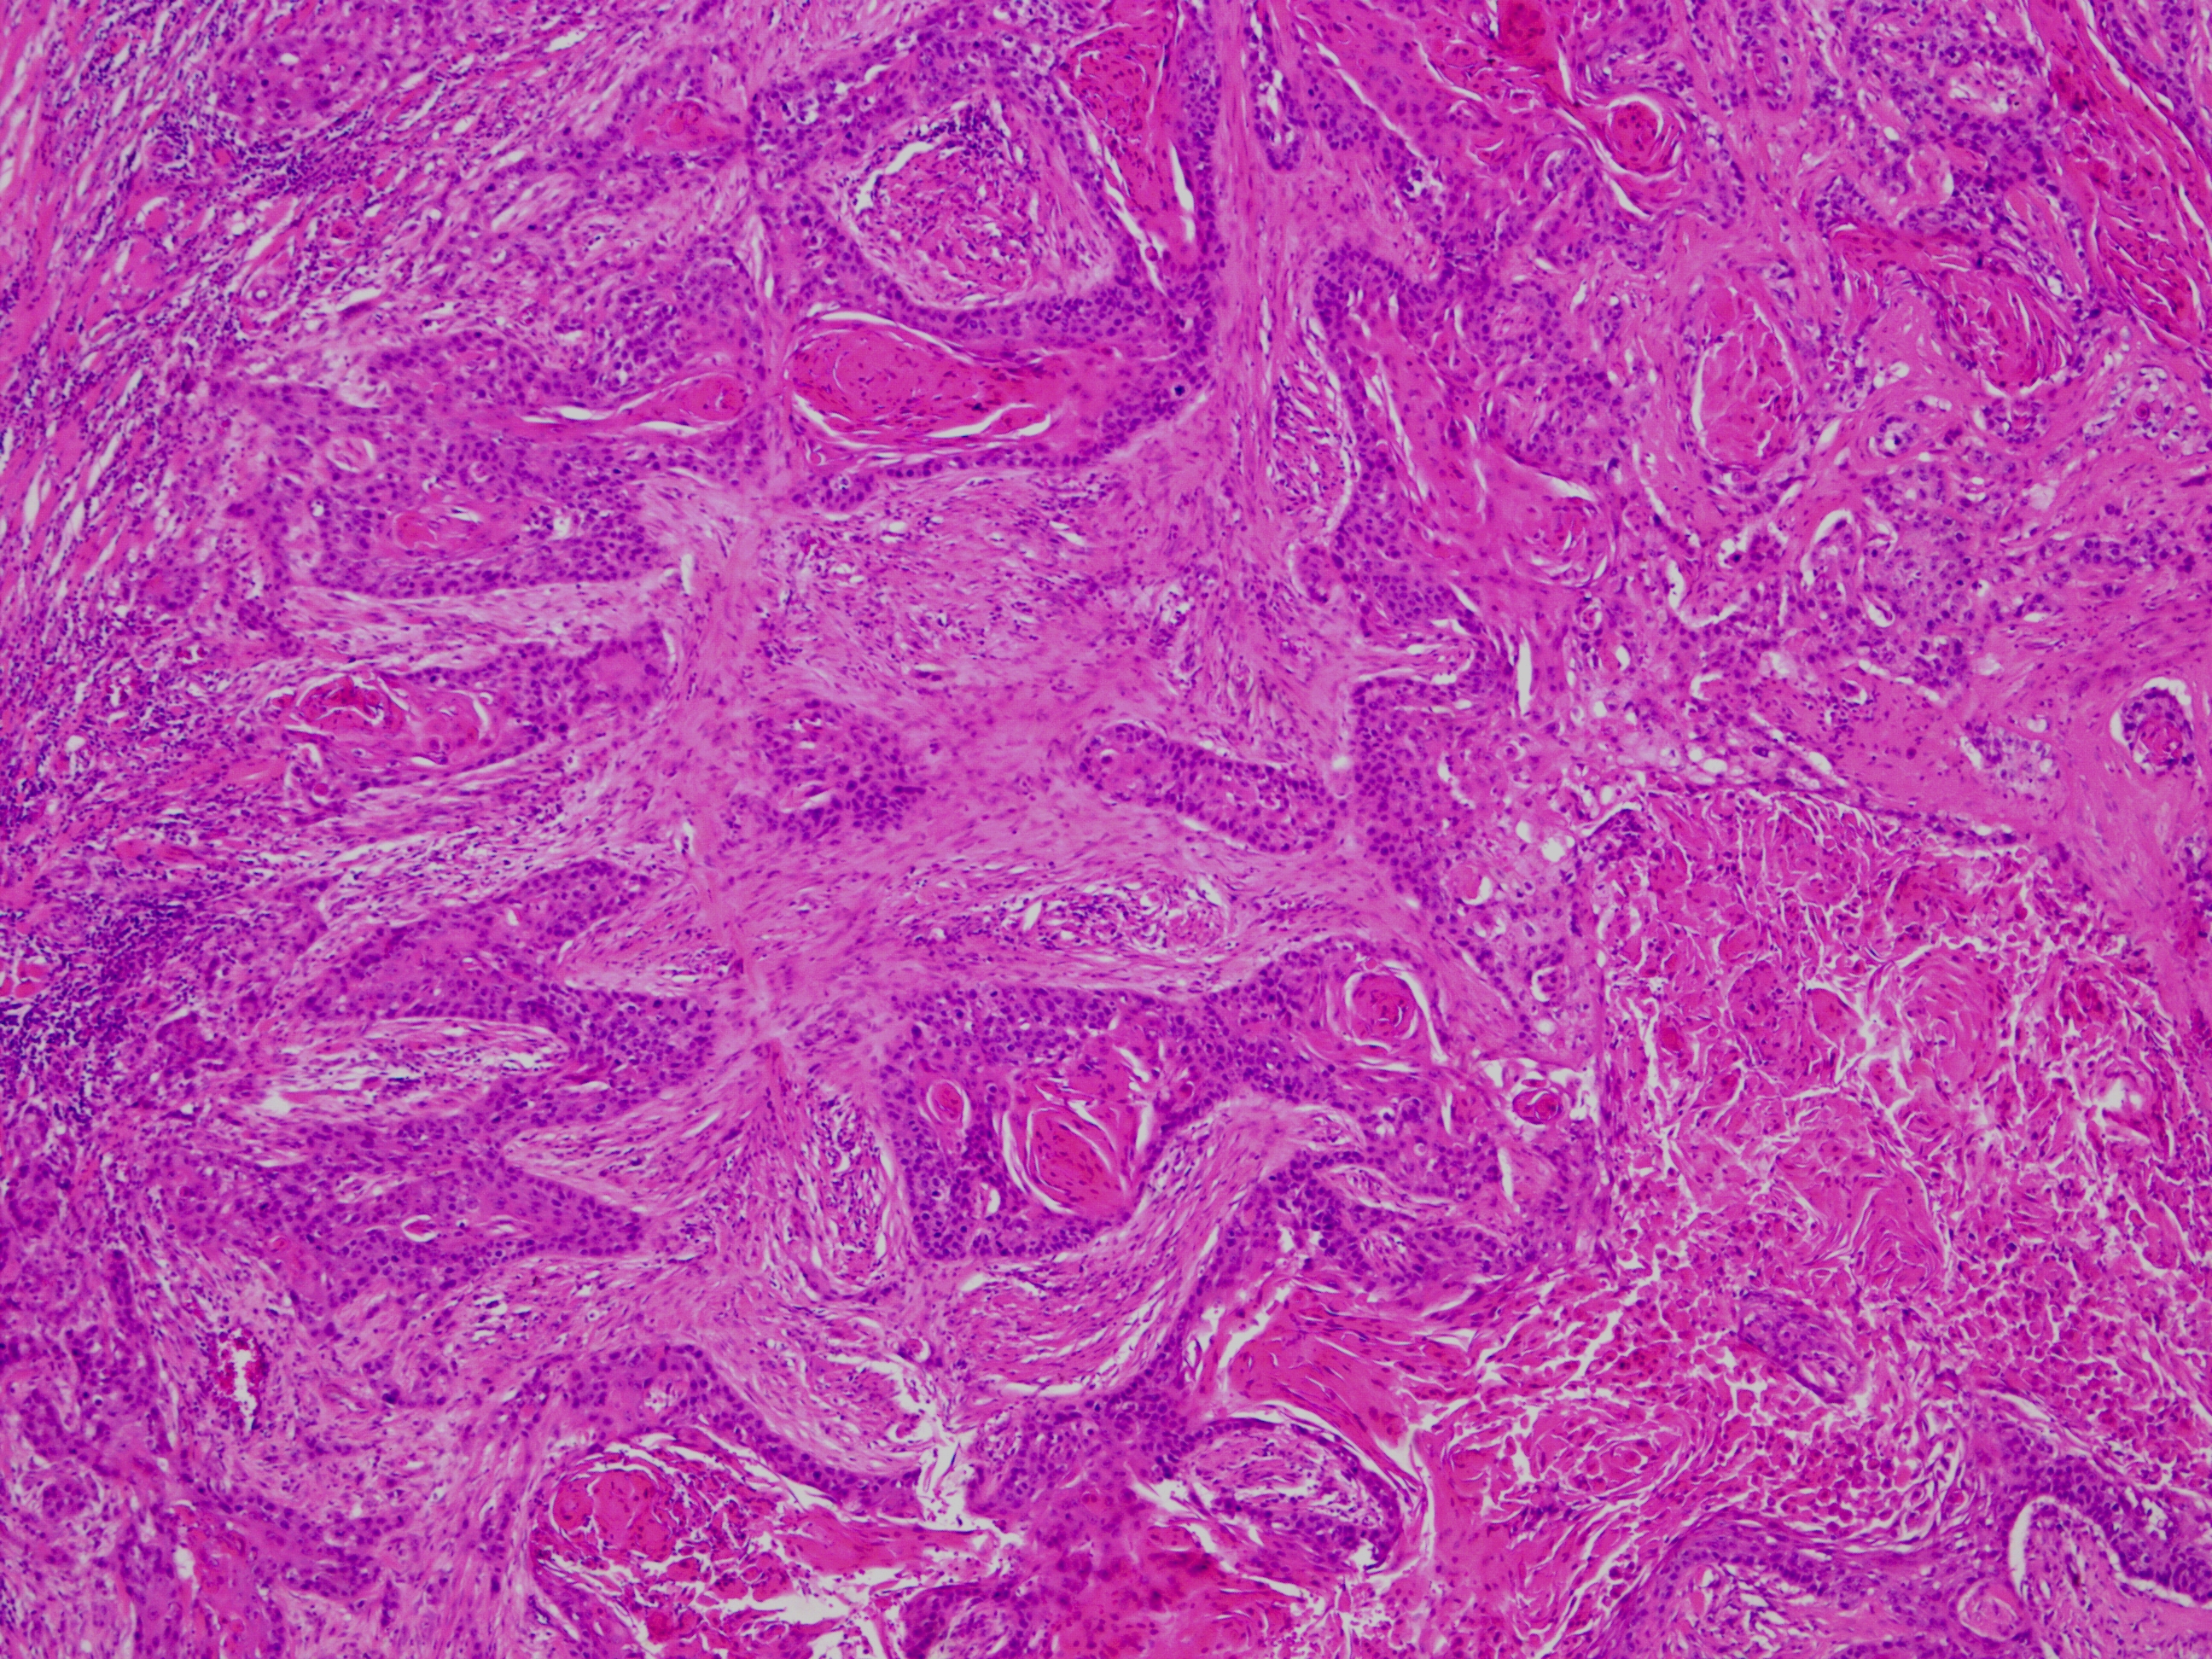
Image 1: H&E stain, original magnification x40.
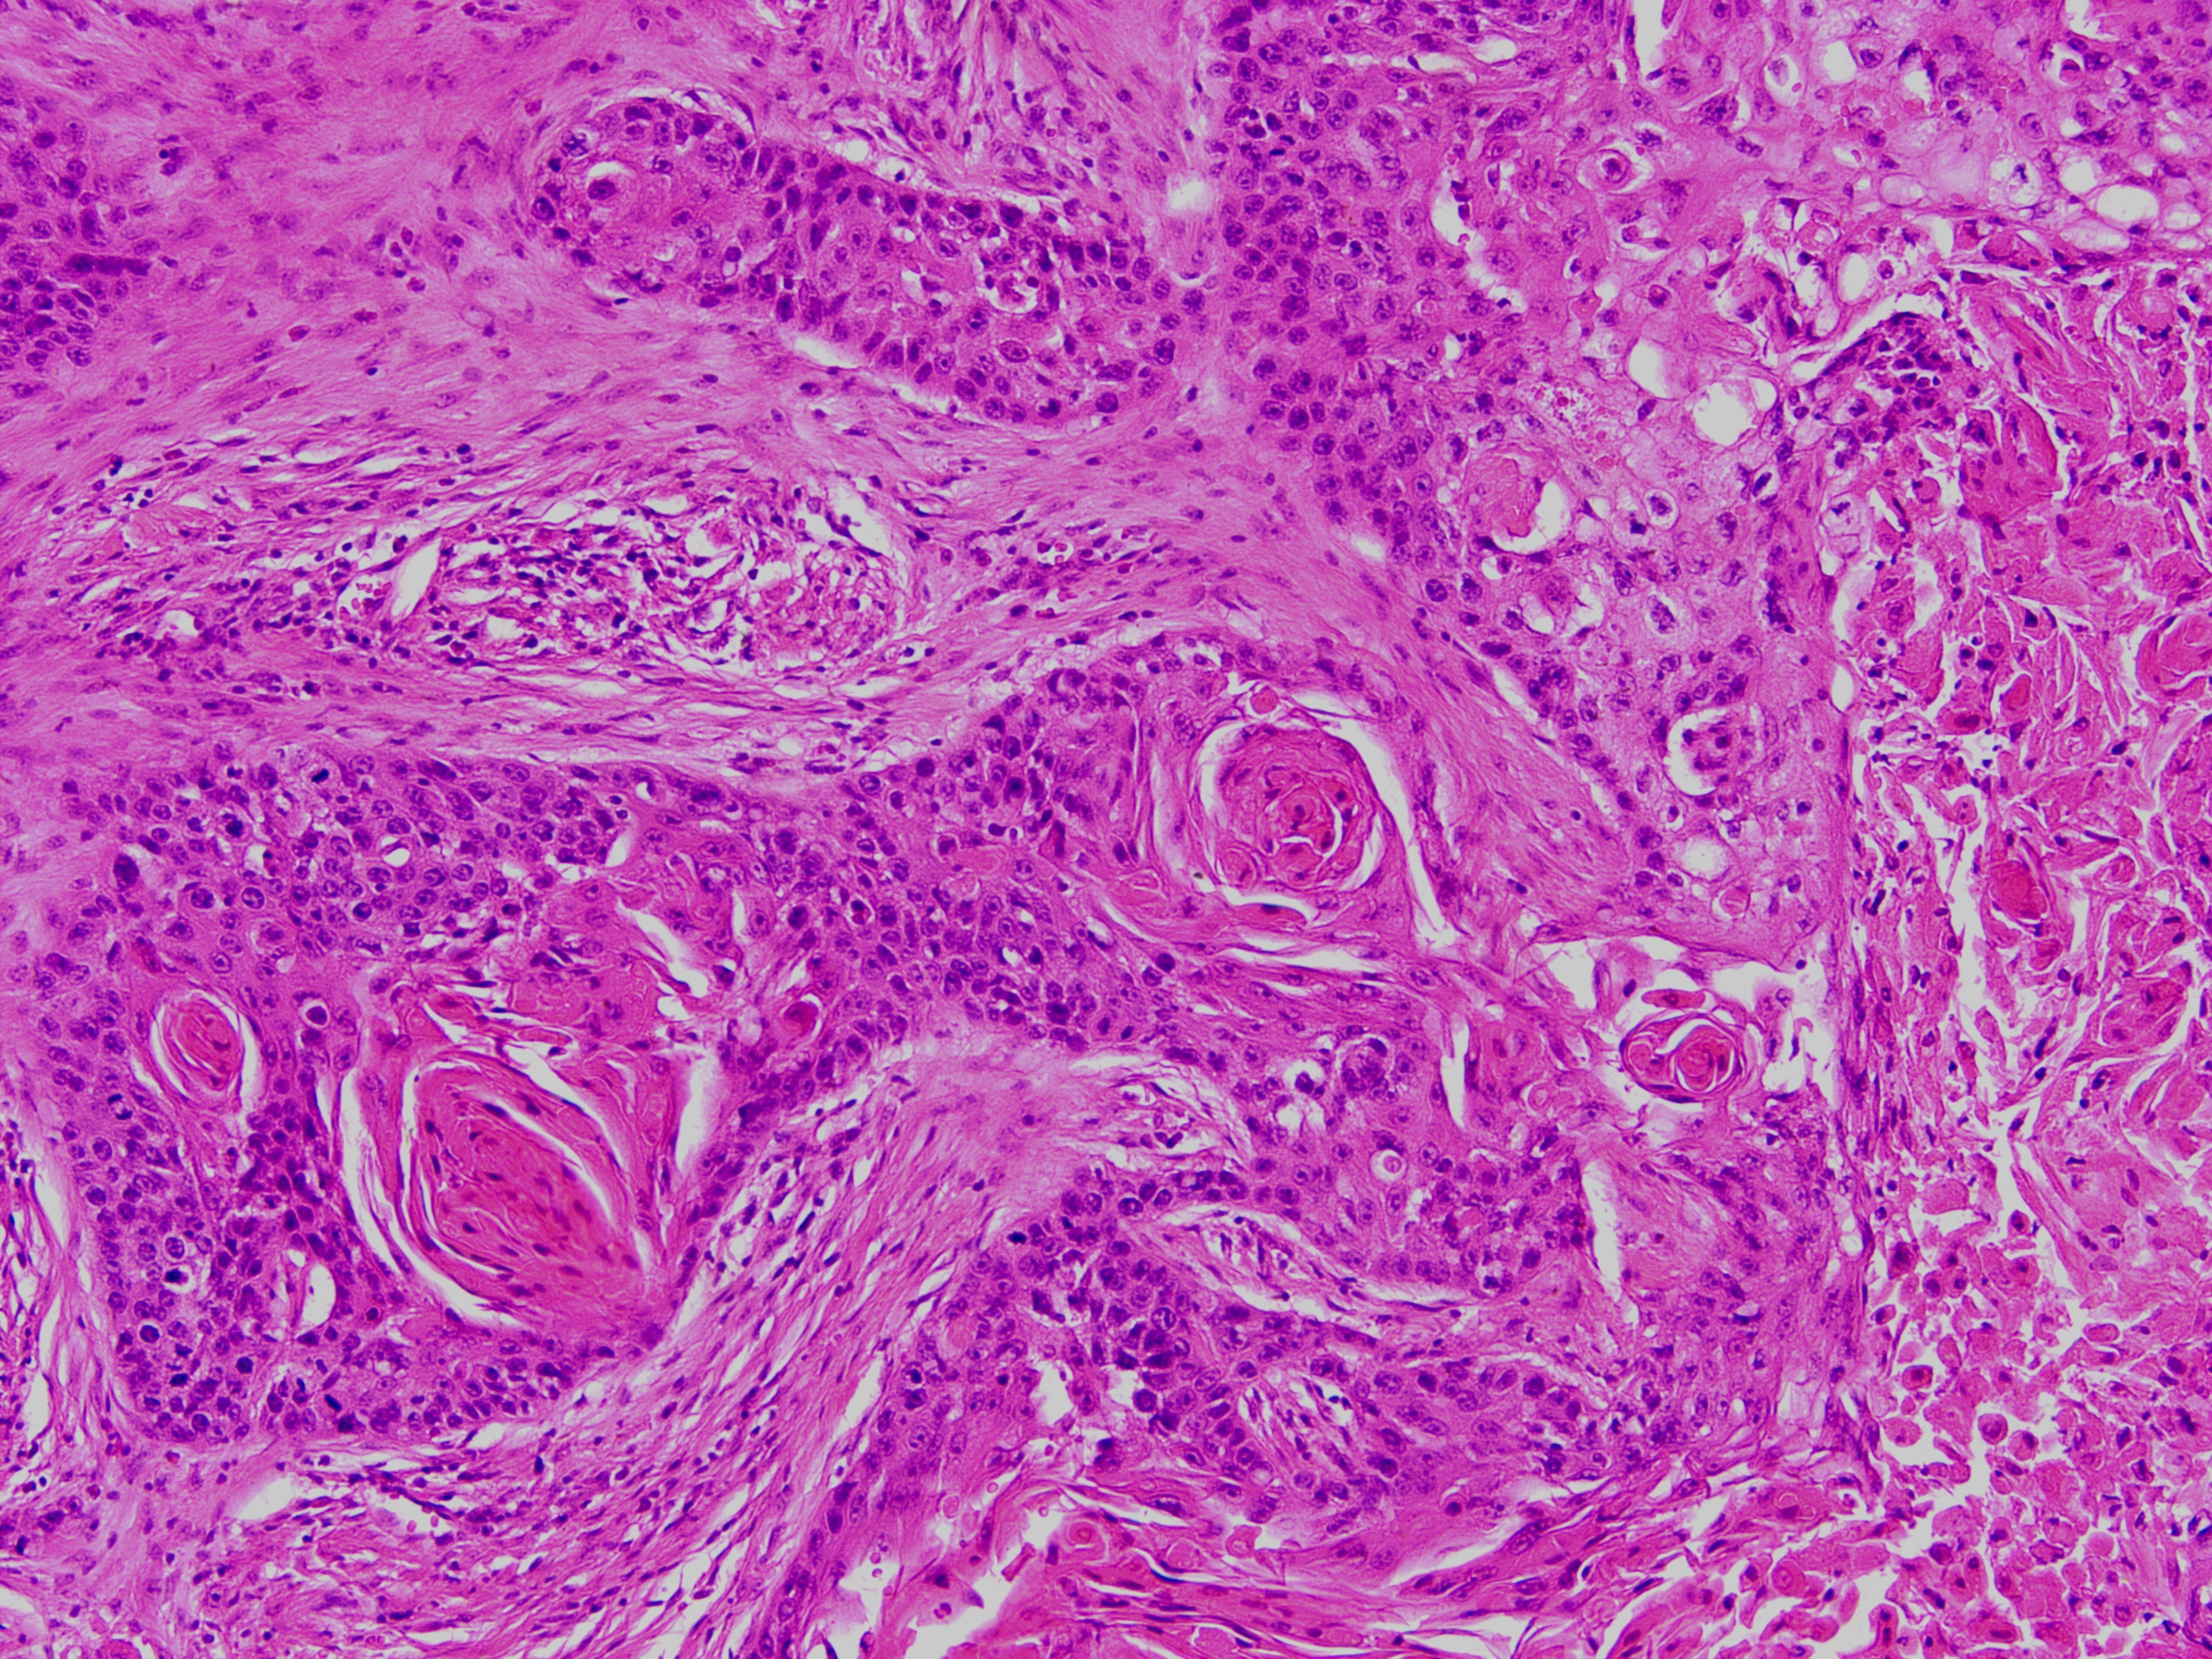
Image 2: H&E stain, original magnification x100.
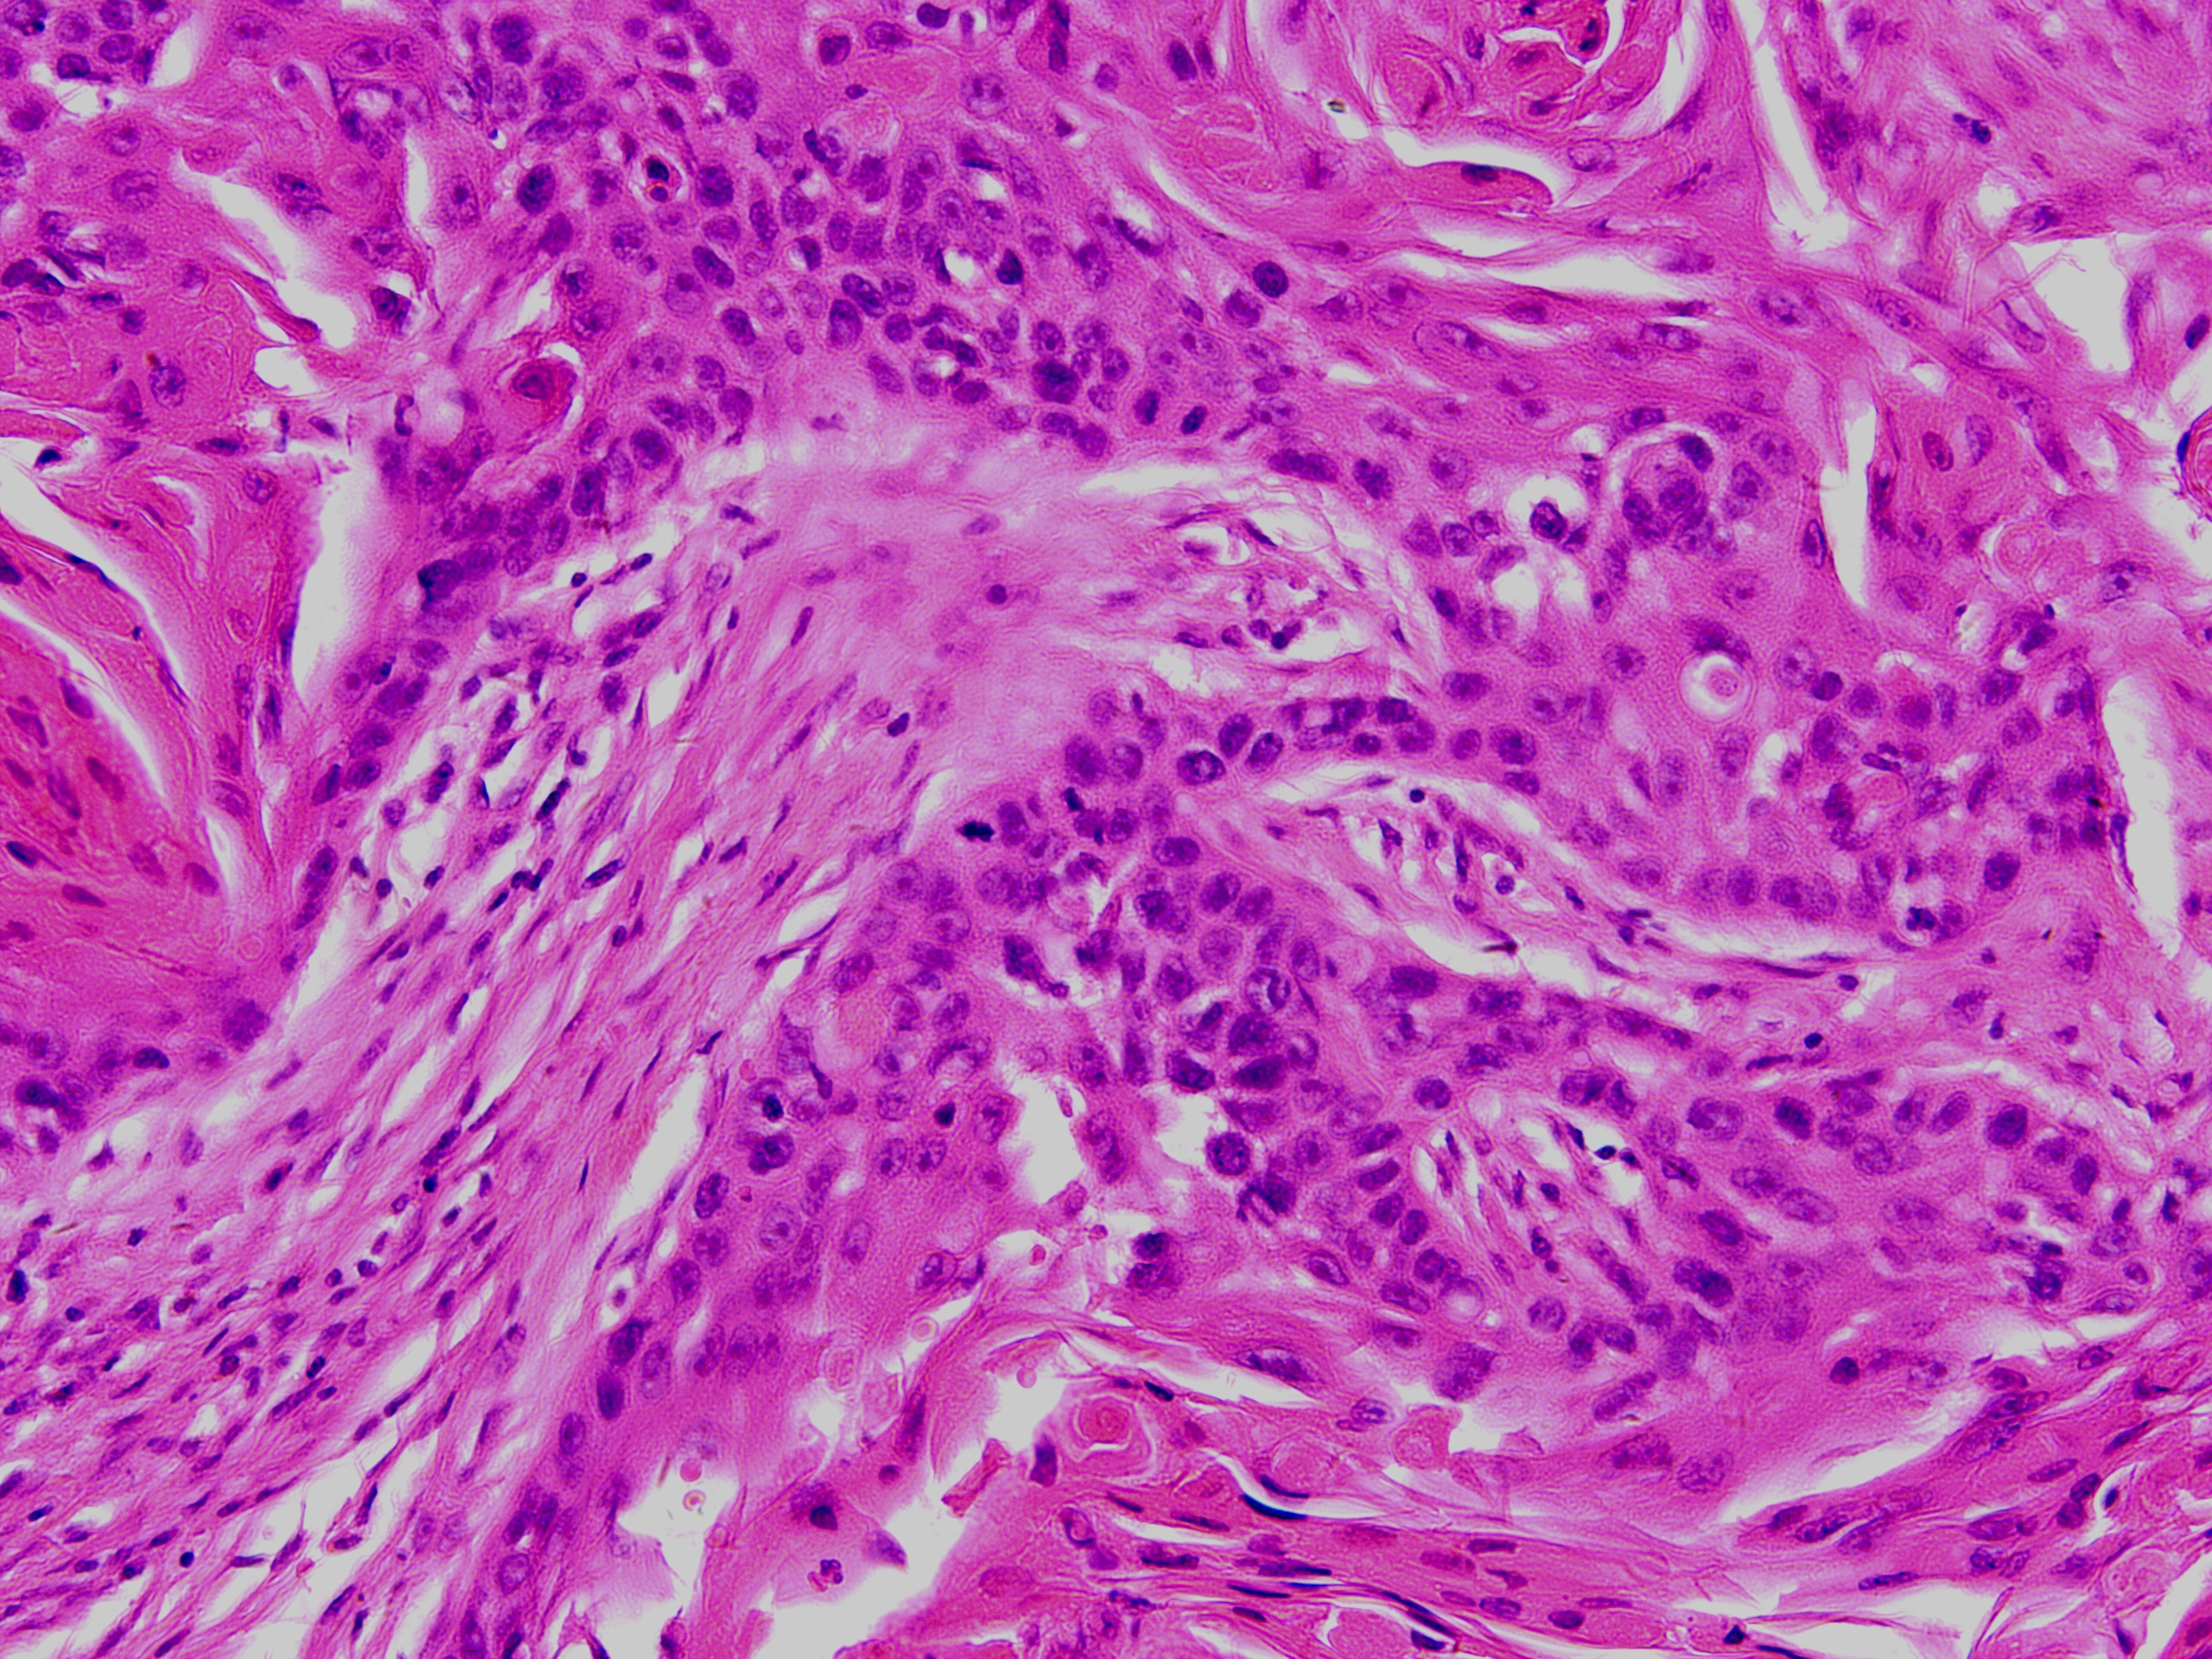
Image 3: H&E stain, original magnification x200.
Formalin-fixed, paraffin-embedded tissue from the inner cheek, stained with H&E; three microscope photos from the center of the lesion.
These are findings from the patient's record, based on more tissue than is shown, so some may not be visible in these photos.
The diagnosis is oral squamous cell carcinoma, well differentiated. Recorded findings include vascular invasion and regional lymph node metastasis. The record shows no perineural invasion (PNI). The resection margin was recorded as clear of tumor.